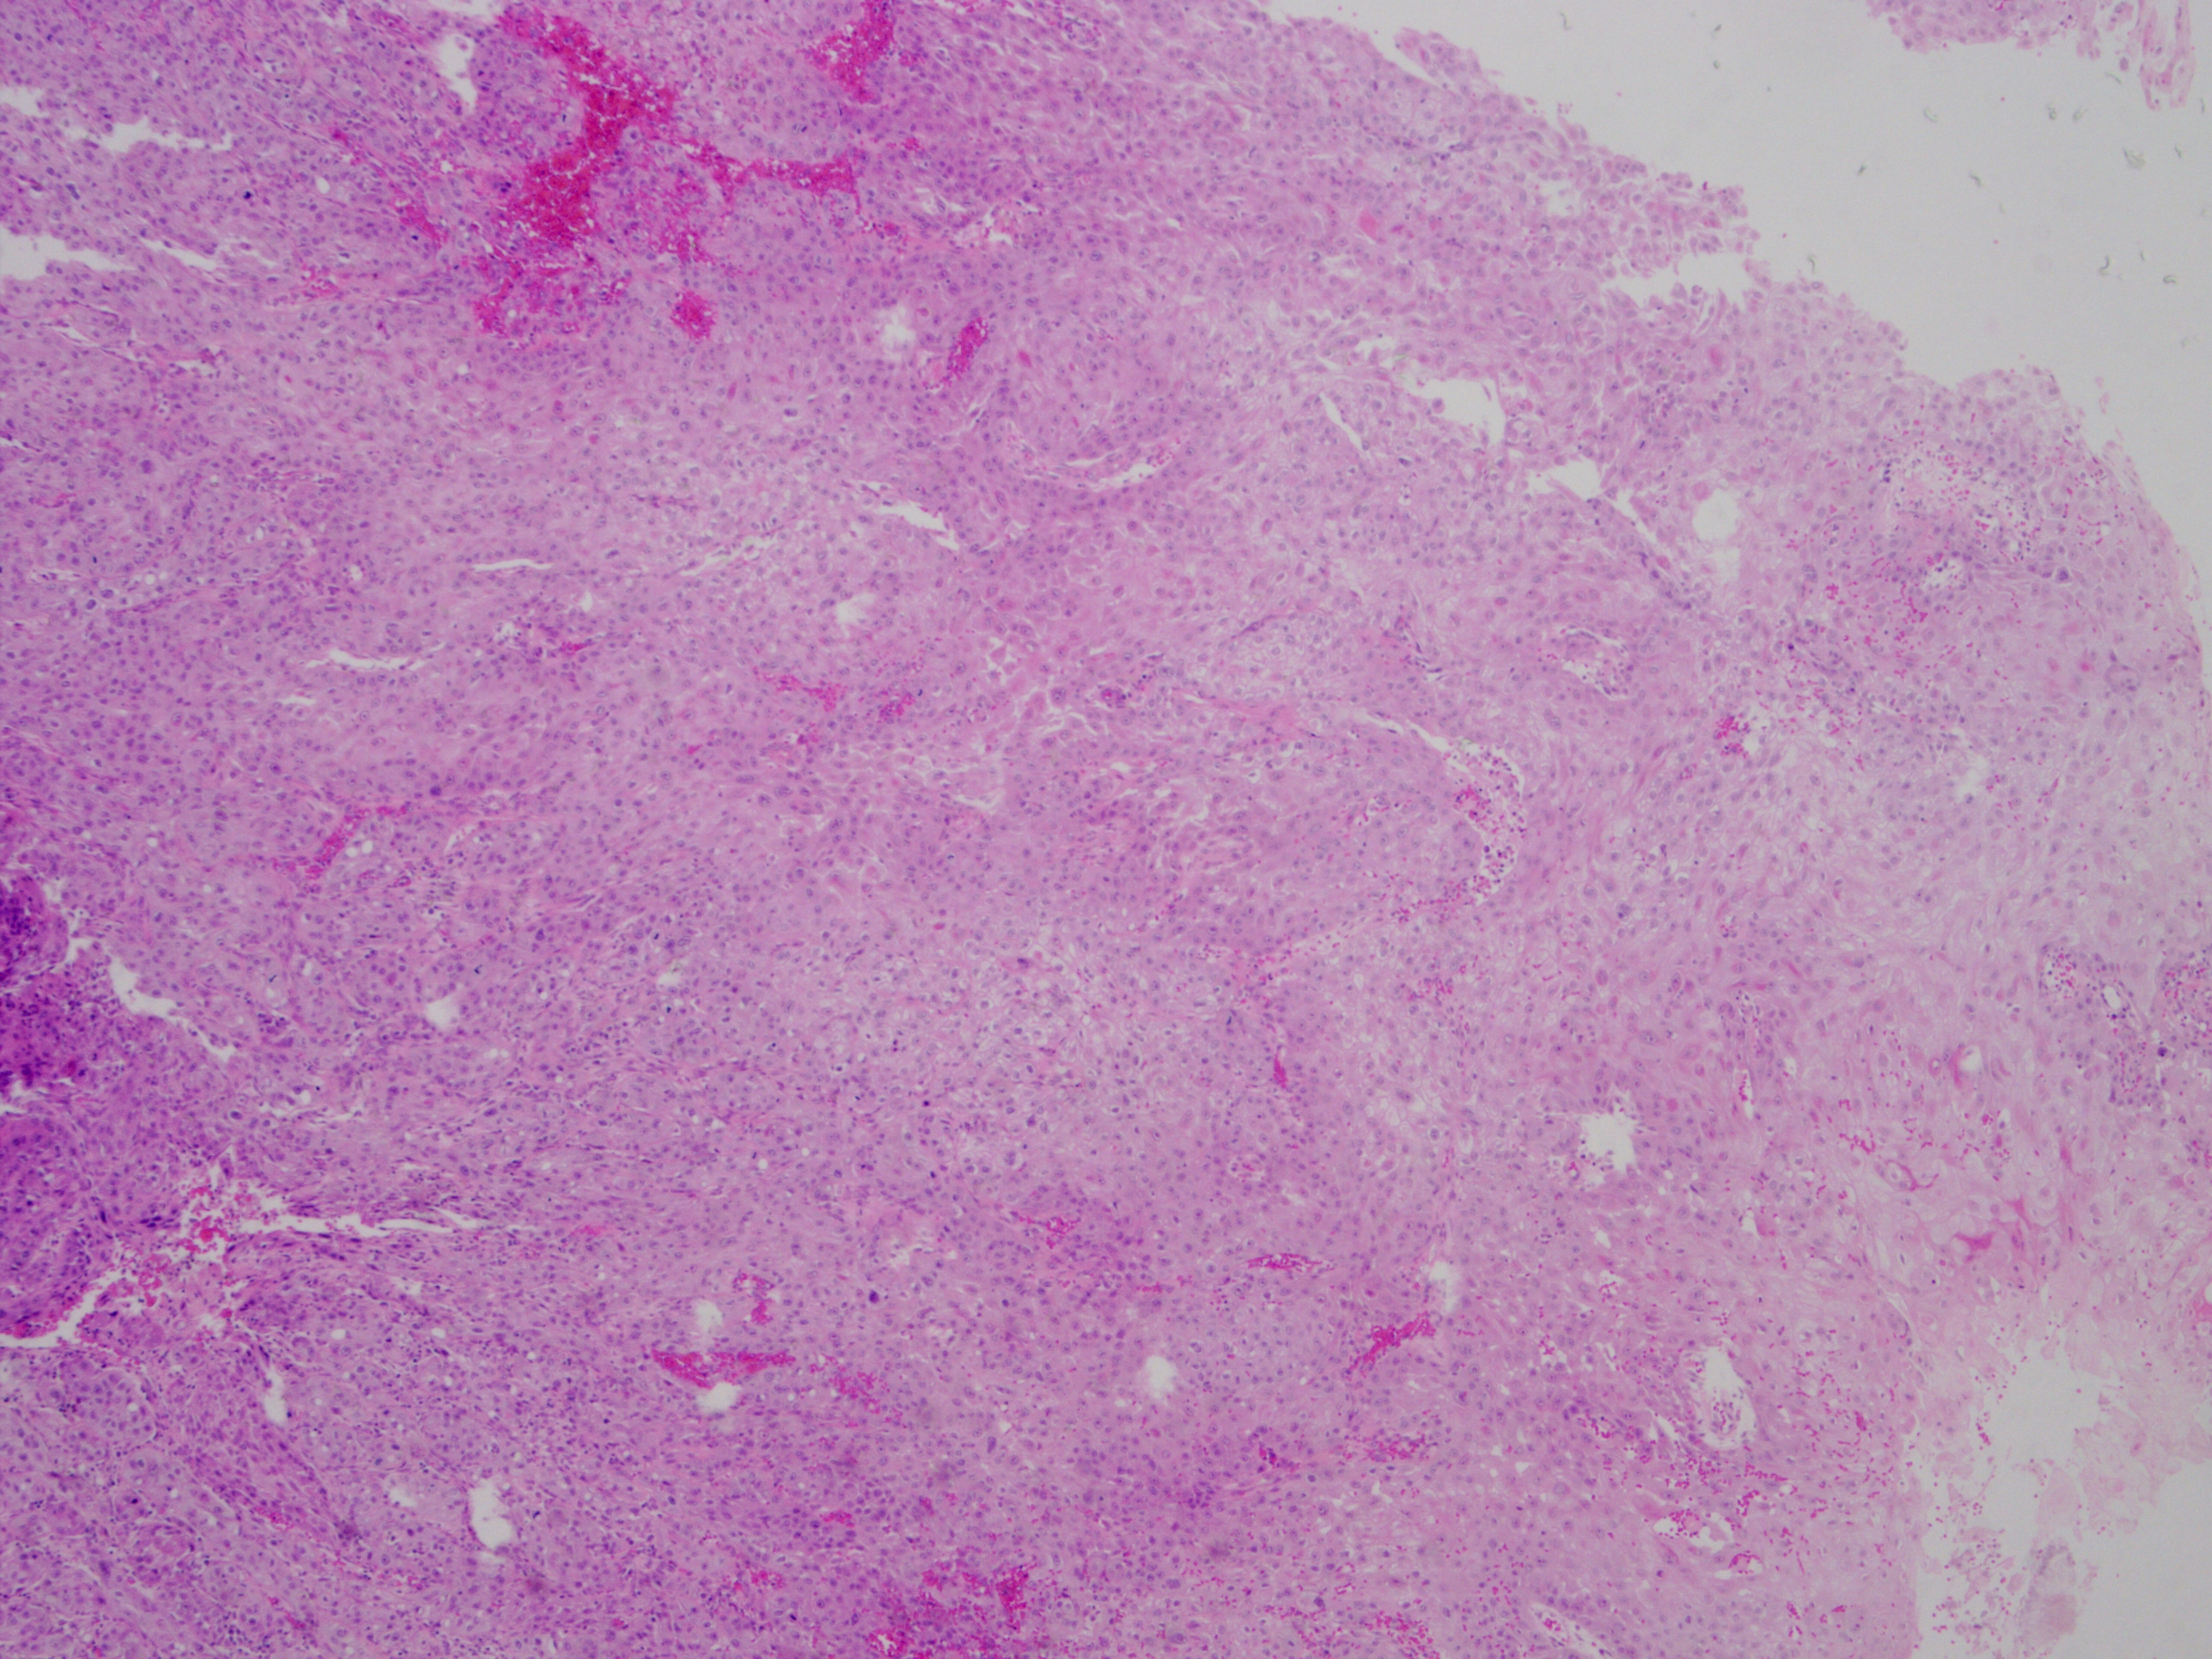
Above: original magnification ×40.
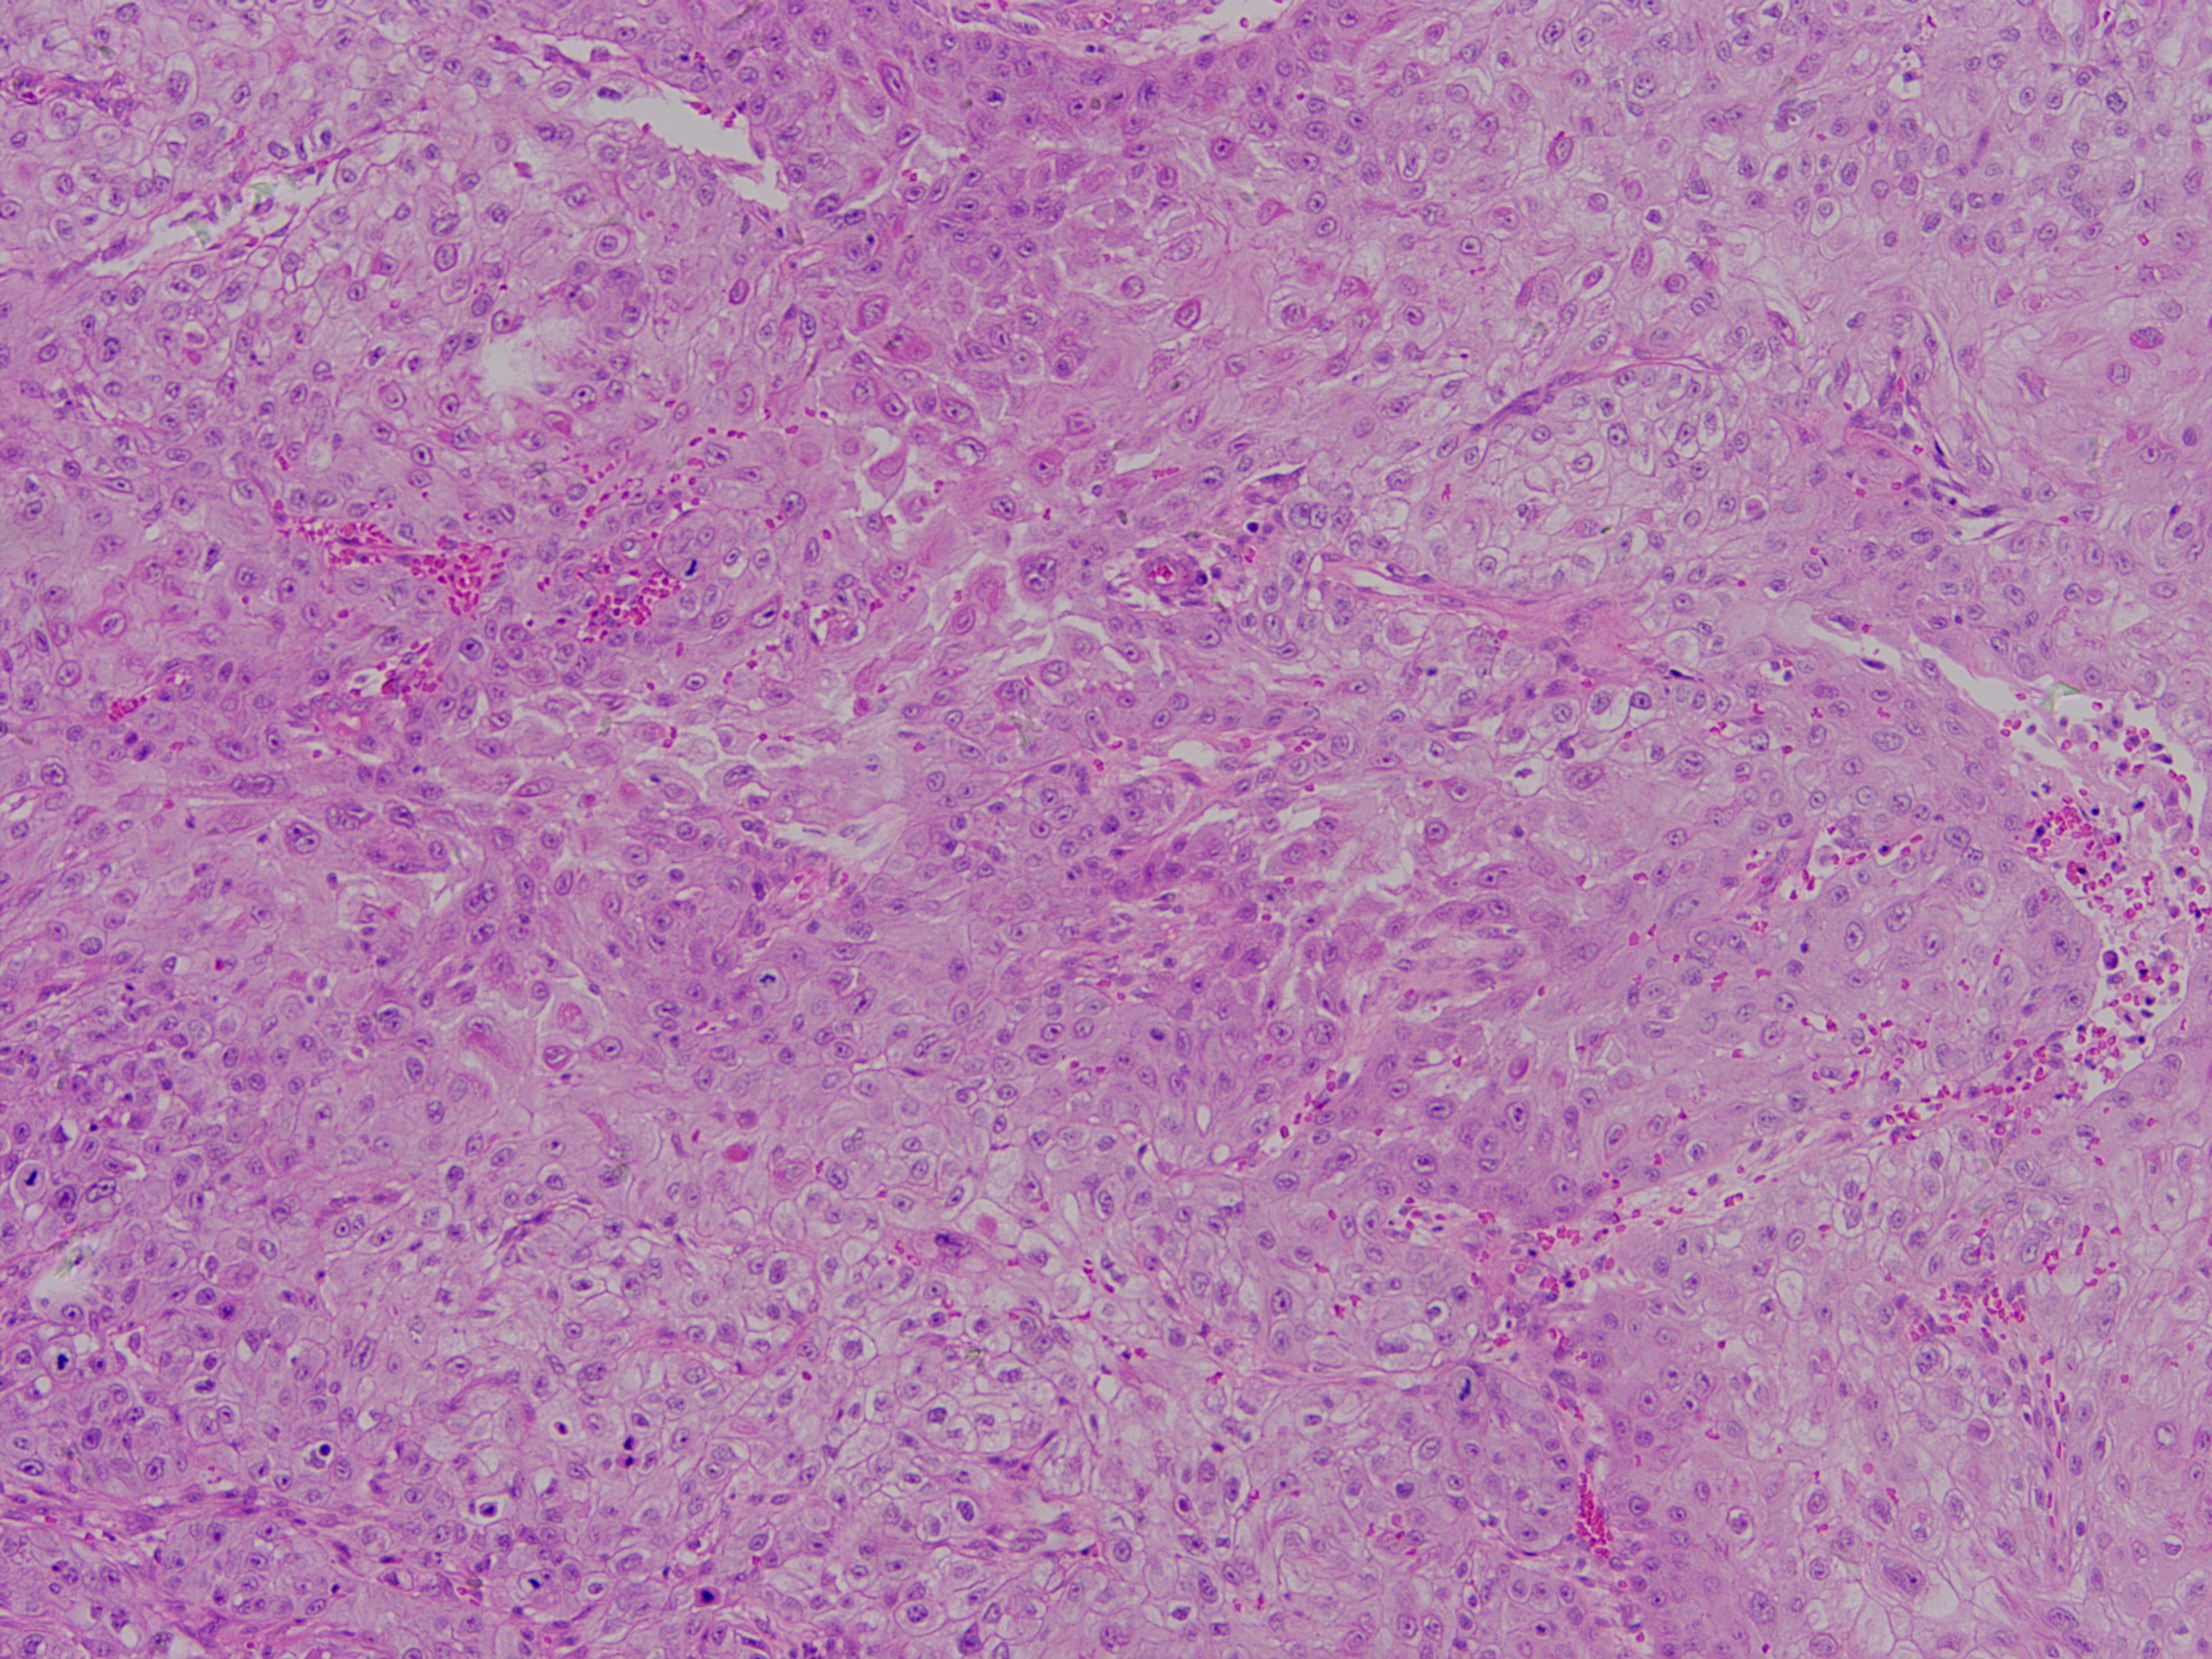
Above: original magnification ×100.
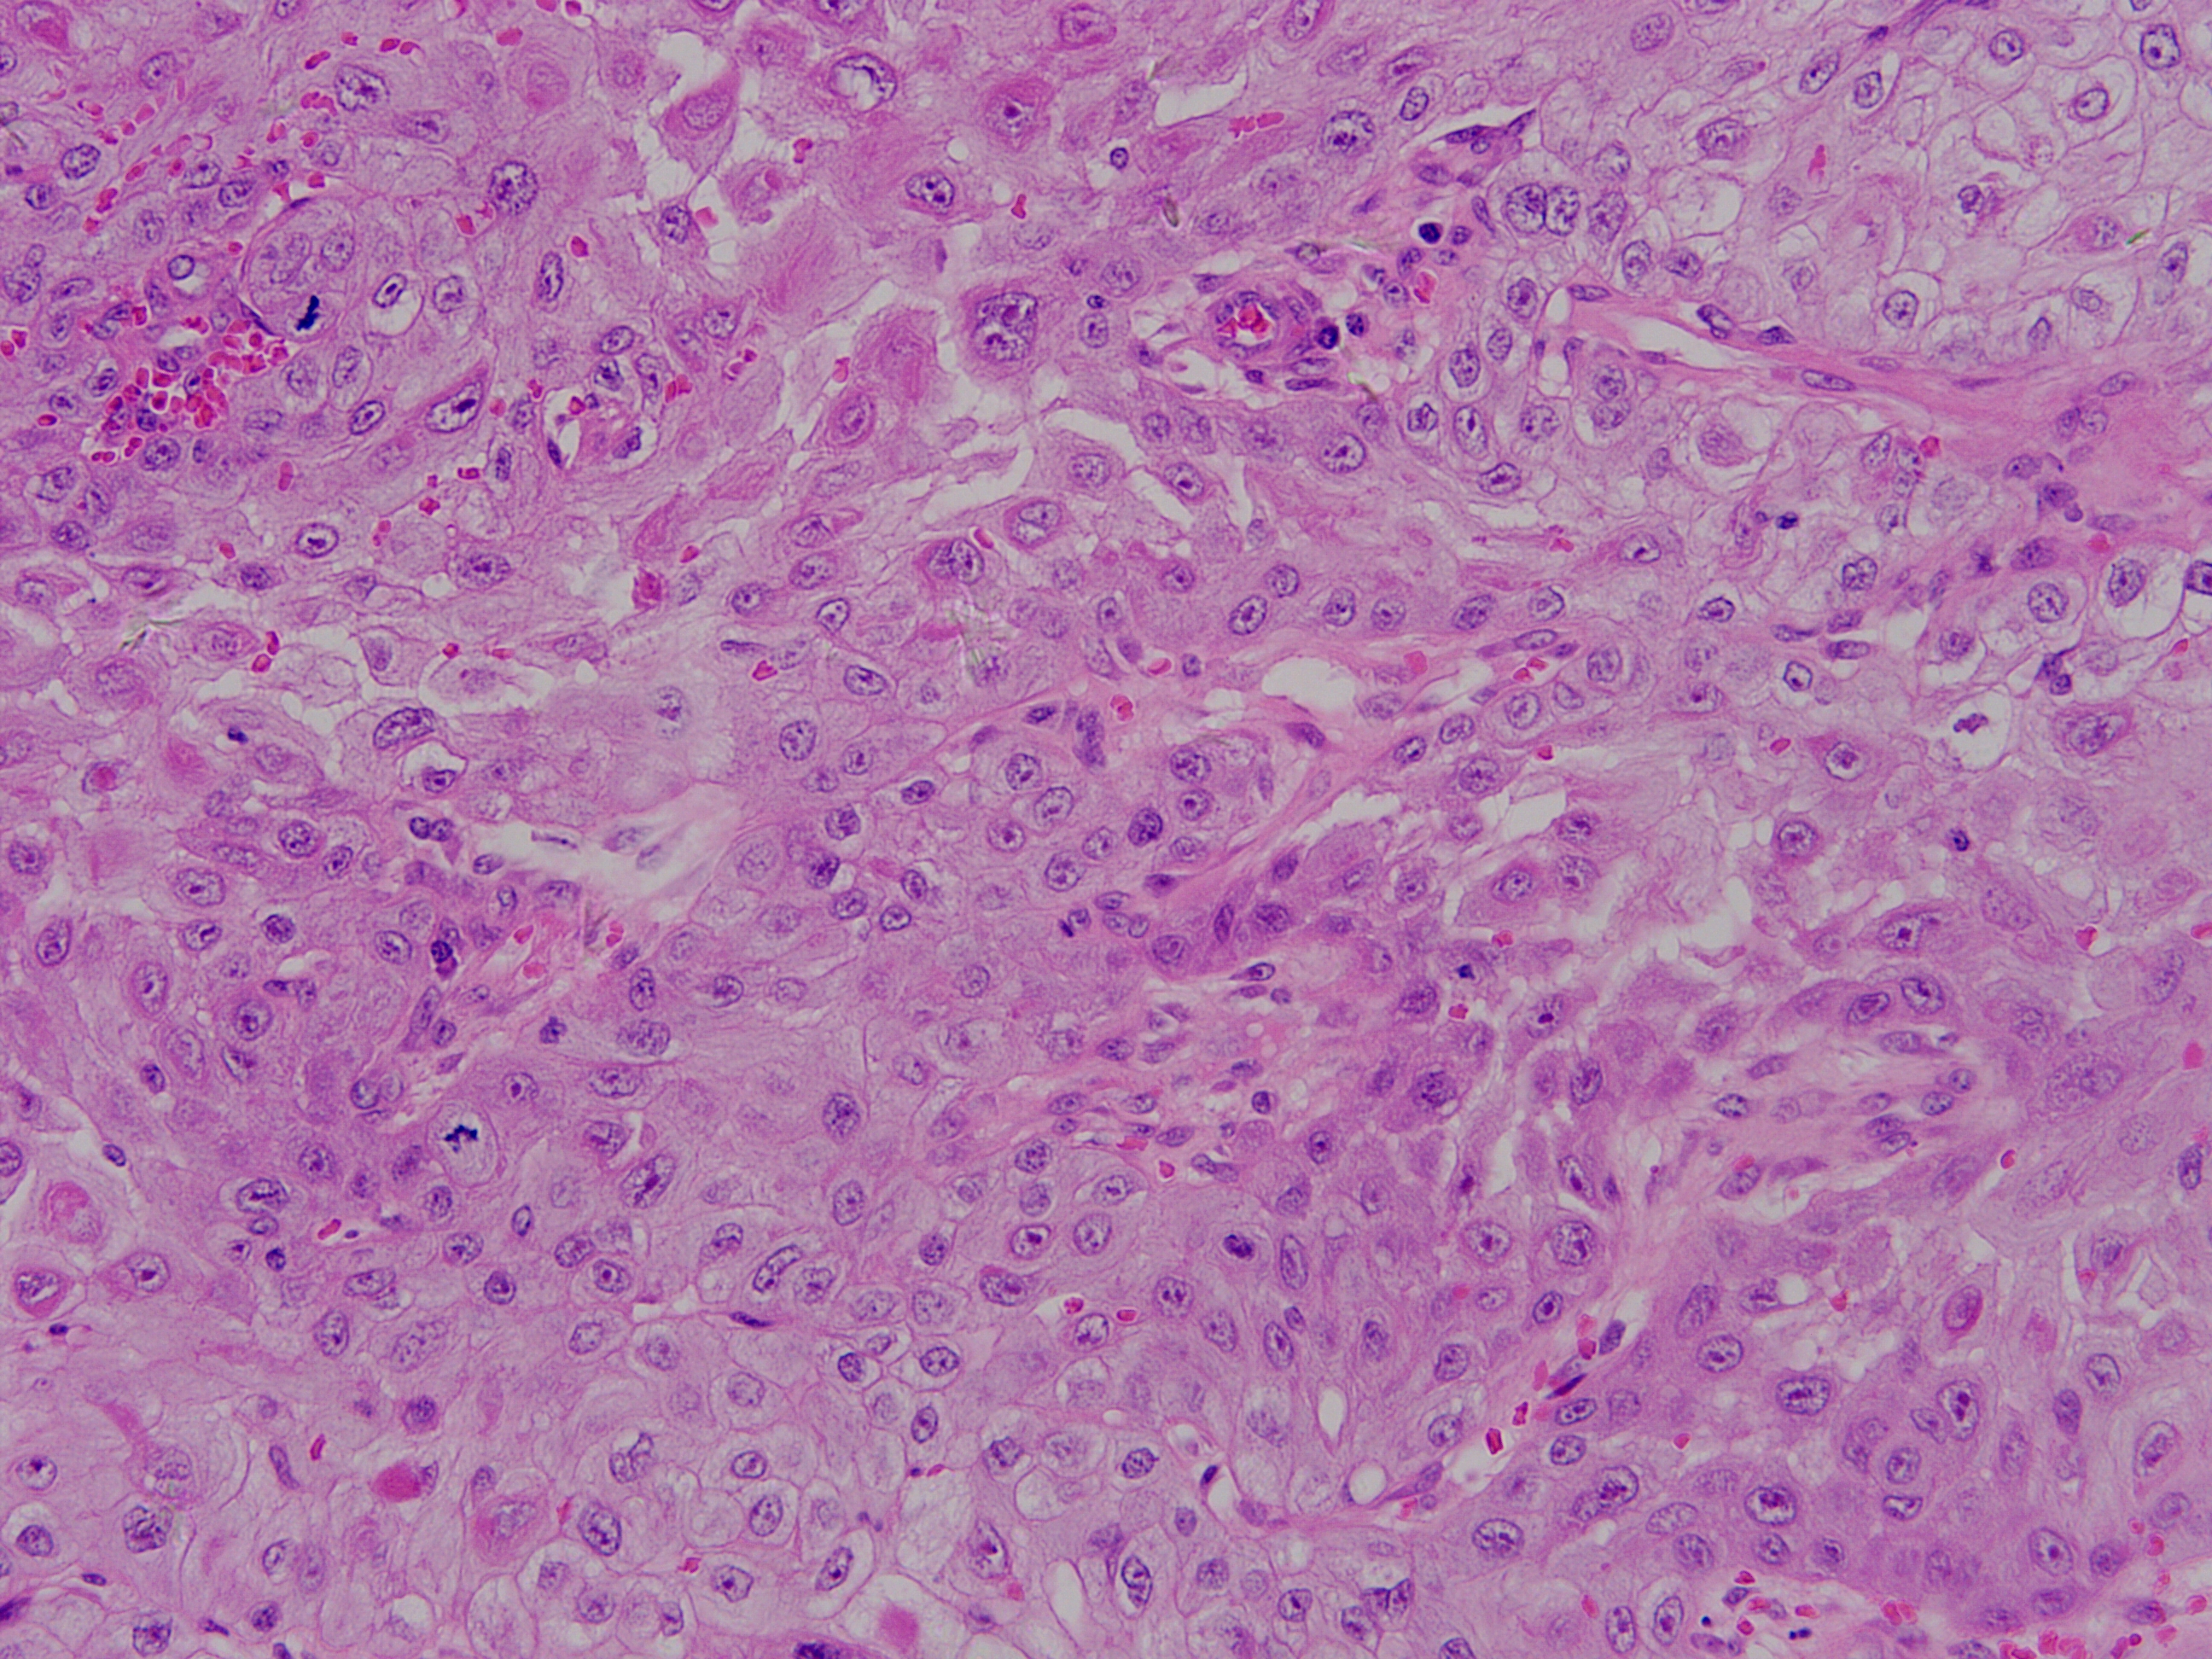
Above: original magnification ×200.
Formalin-fixed, paraffin-embedded tissue from the oropharynx or palate, stained with H&E; three microscope photos from the central part of the tumor.
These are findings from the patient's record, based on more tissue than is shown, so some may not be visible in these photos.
Diagnosis: squamous cell carcinoma
Differentiation: well differentiated
Perineural invasion (PNI): not noted
Vascular invasion: not noted
Lymph node metastasis: noted
Resection margin: clear of tumor